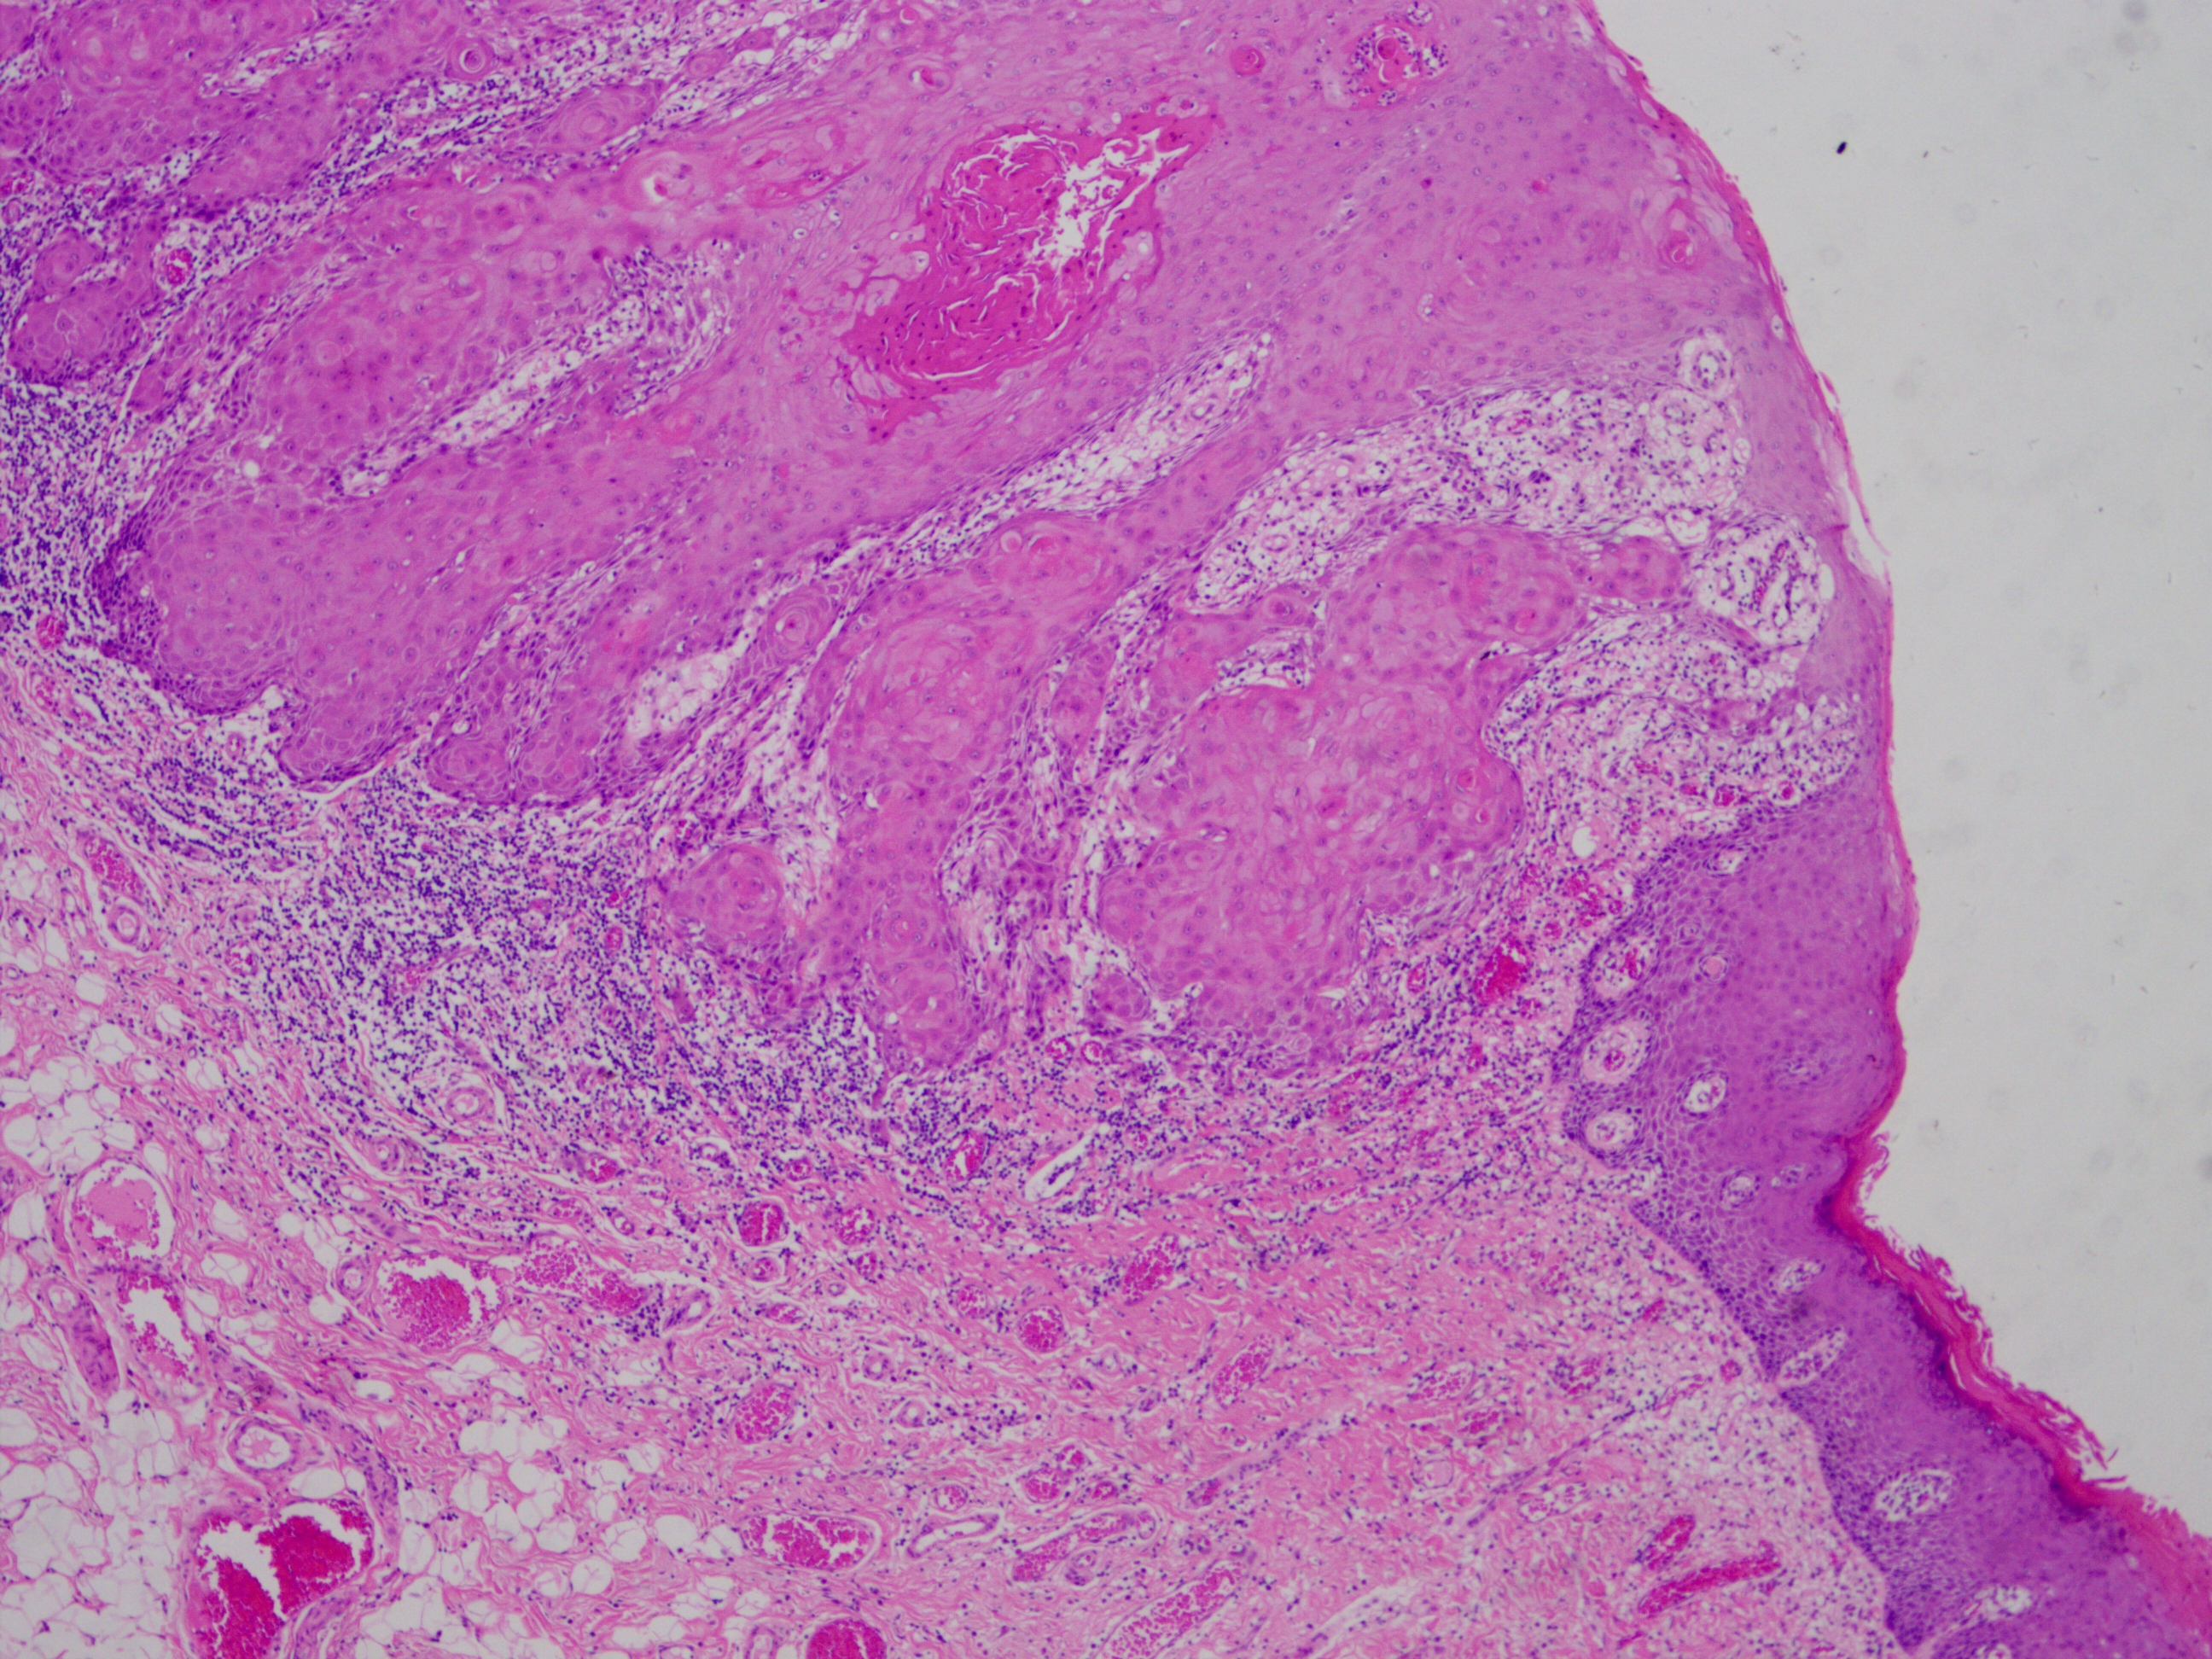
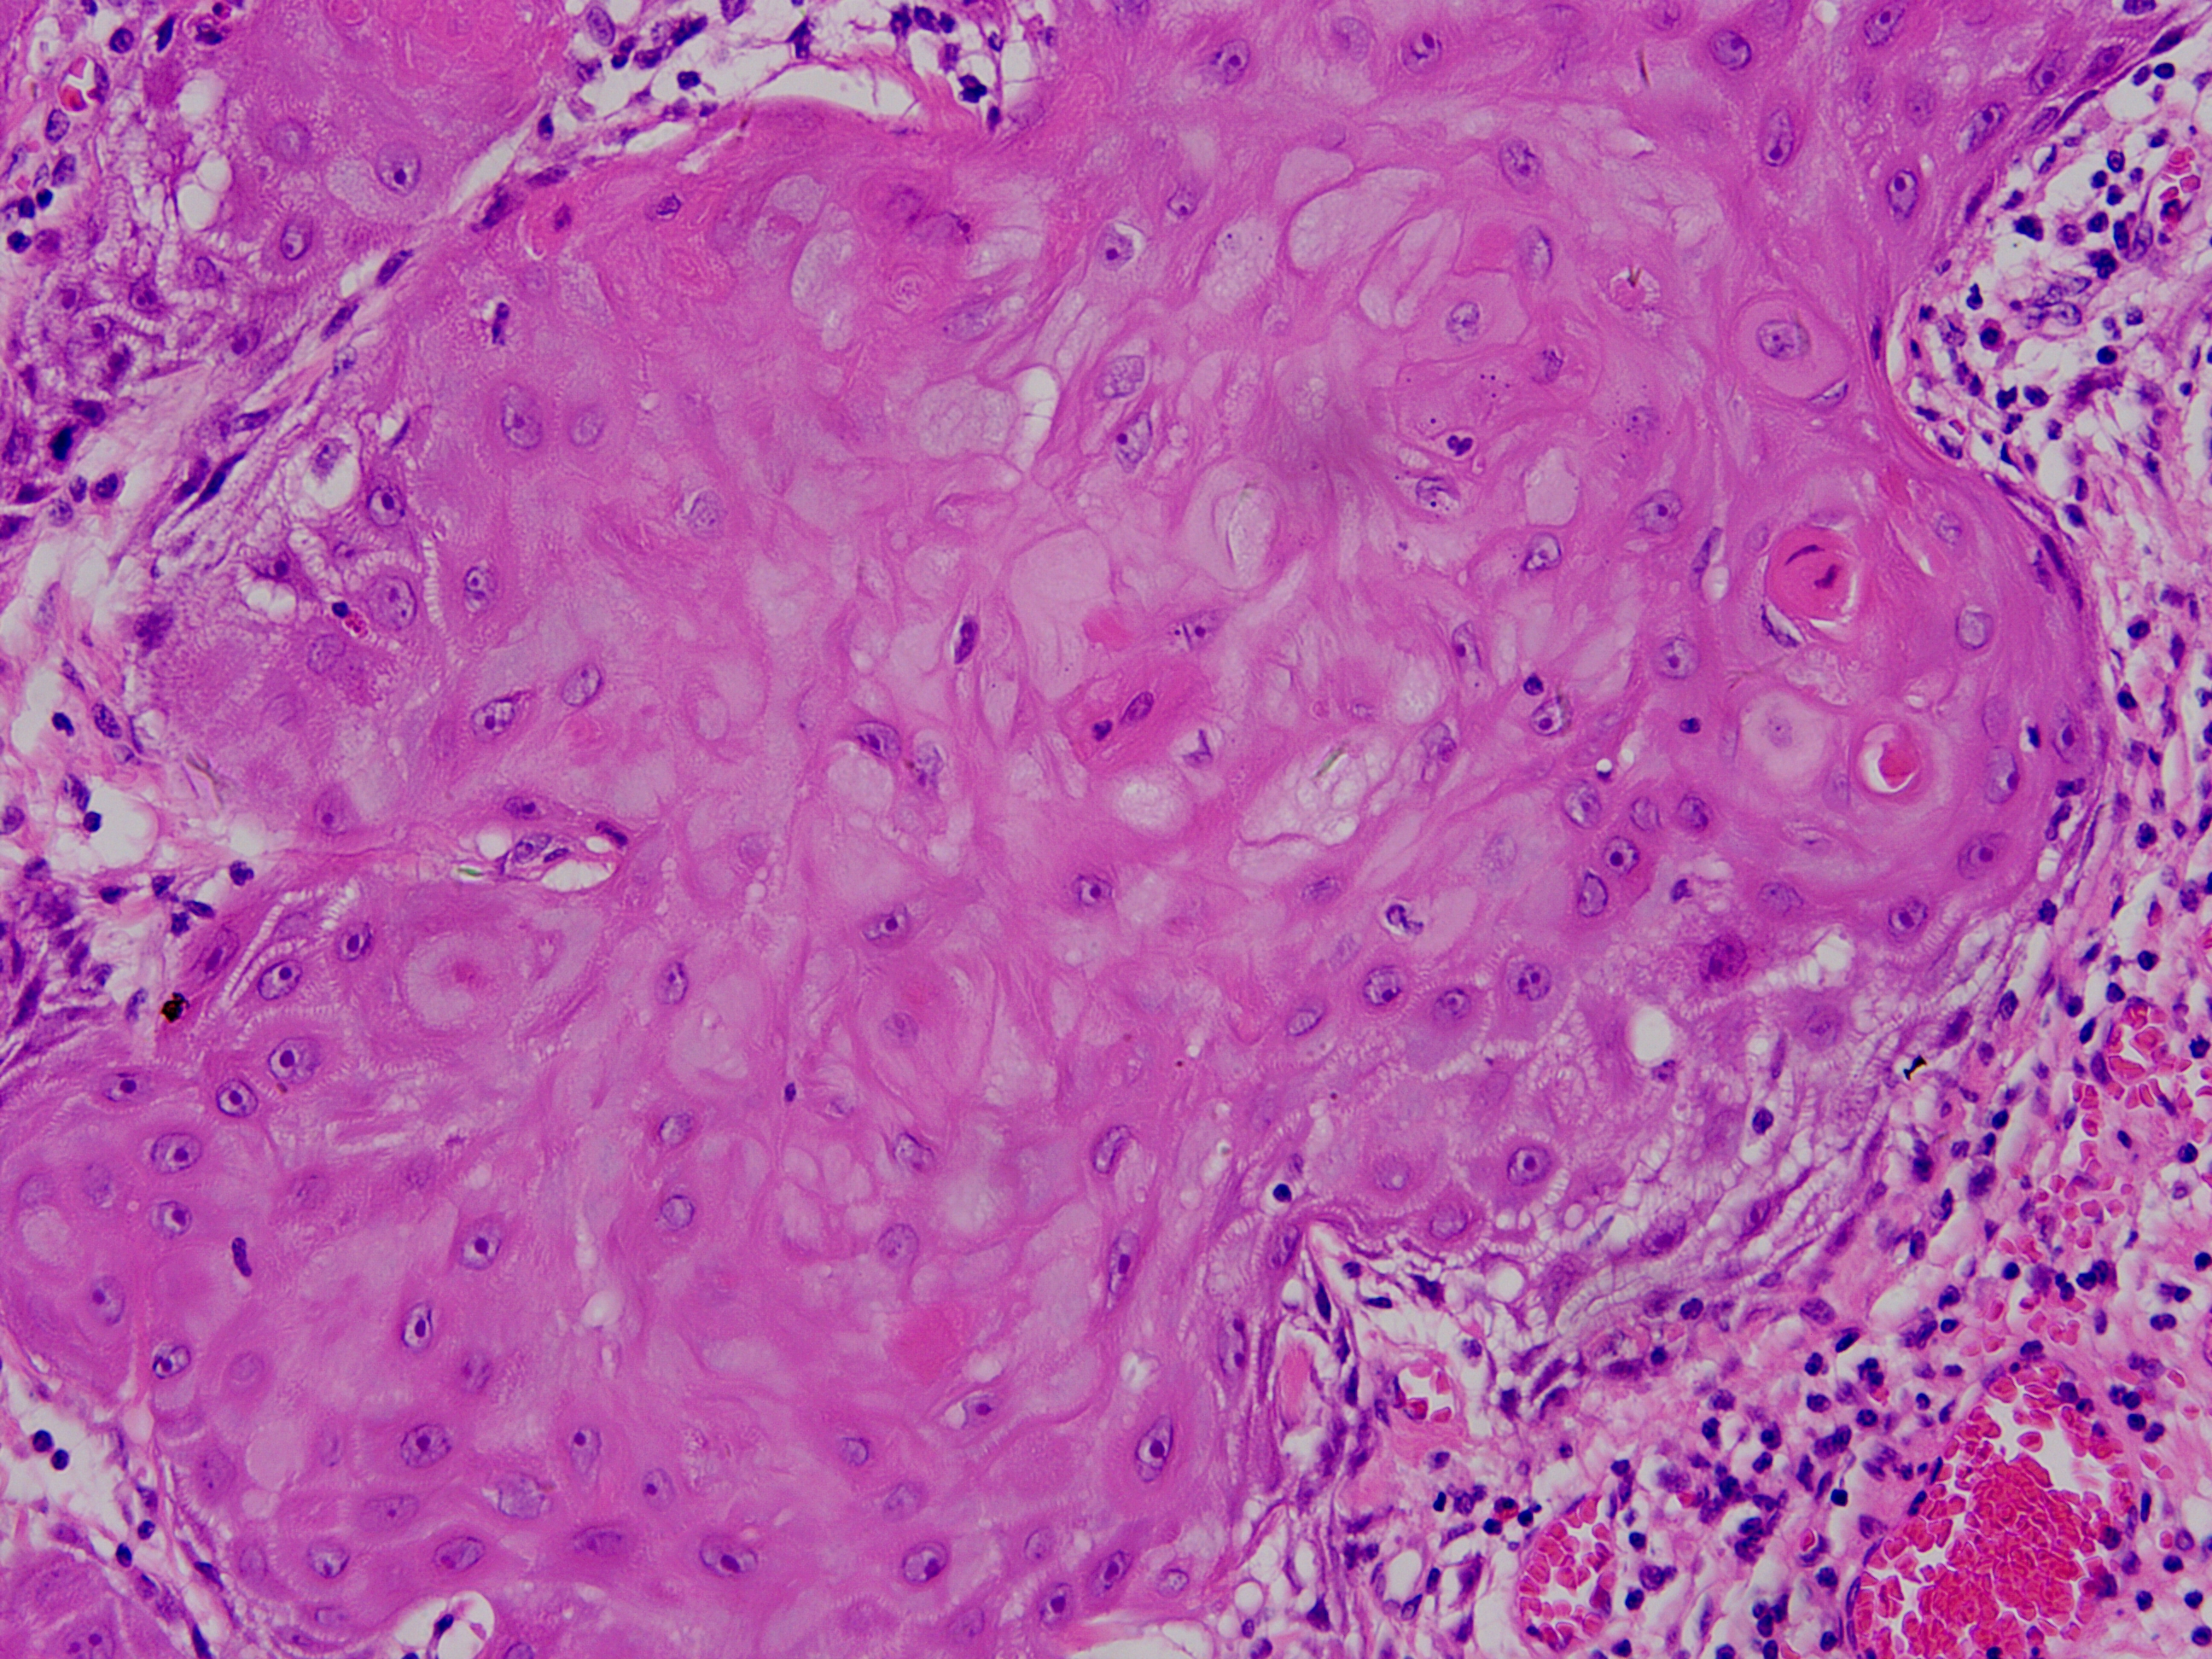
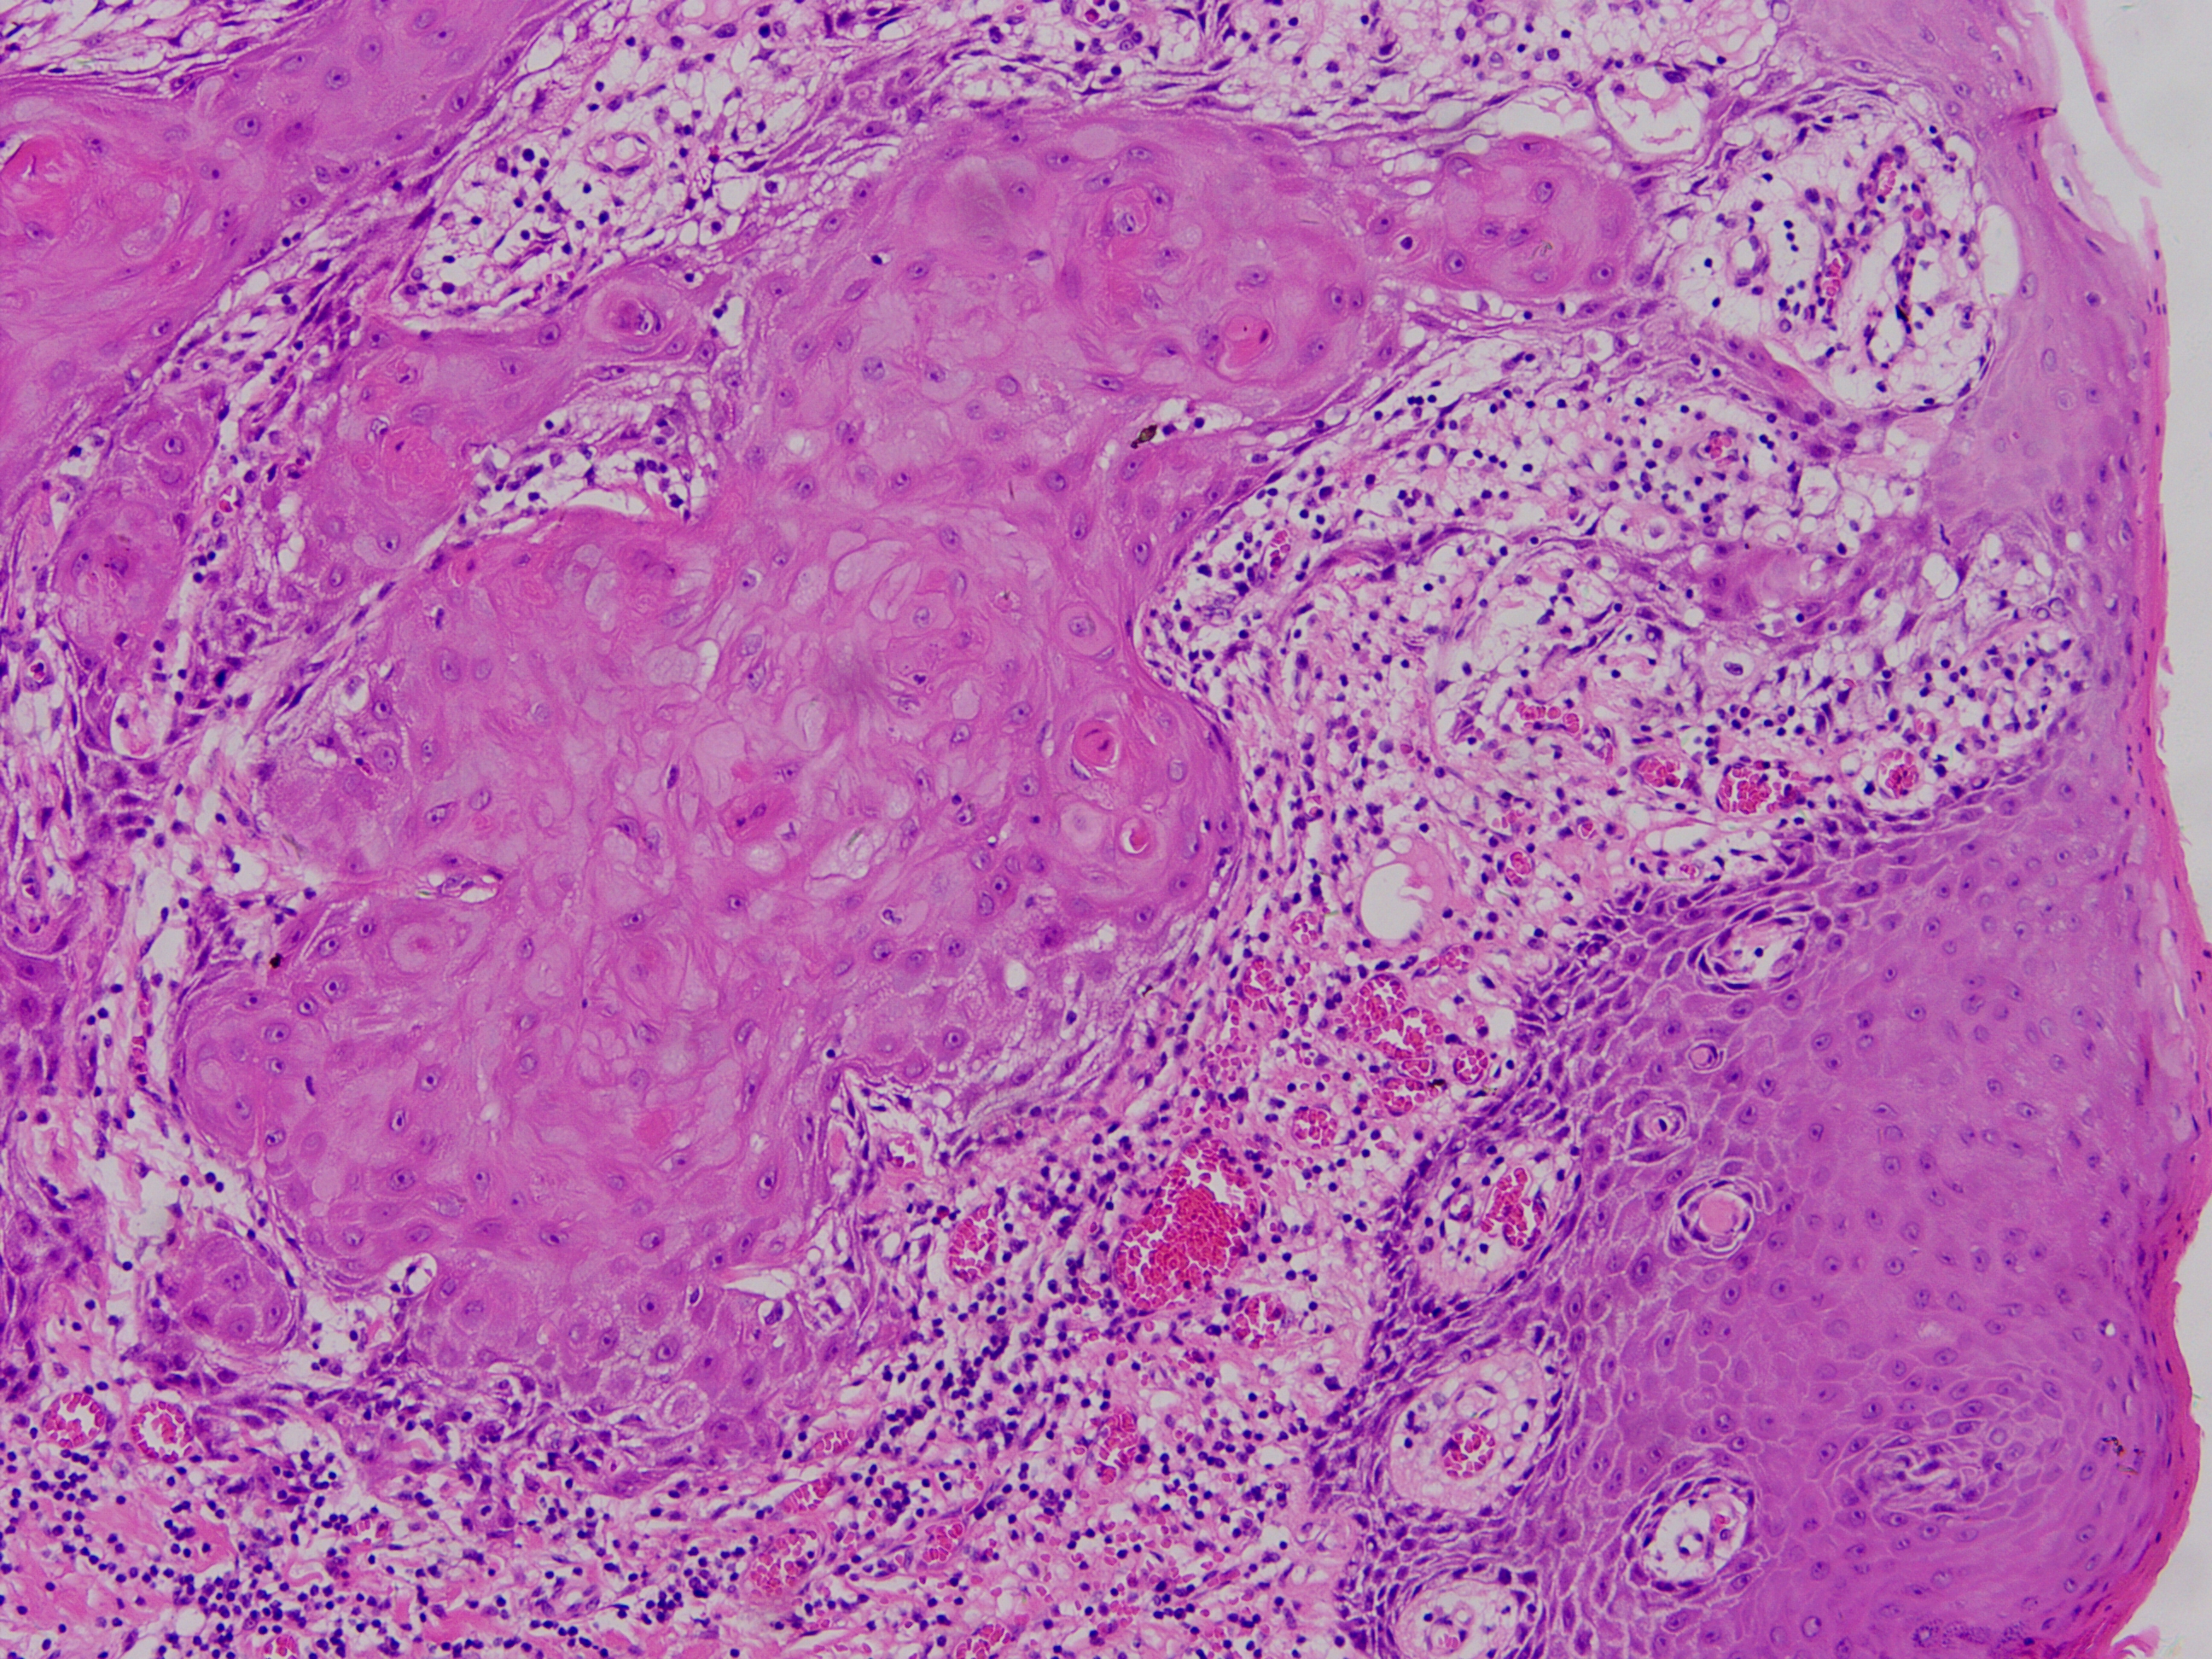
H&E section from the tongue showing the lesion at ×40, ×200 and ×100, in that order.
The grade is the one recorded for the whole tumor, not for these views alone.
Diagnosis: oral squamous cell carcinoma
Histologic grade: moderately differentiated